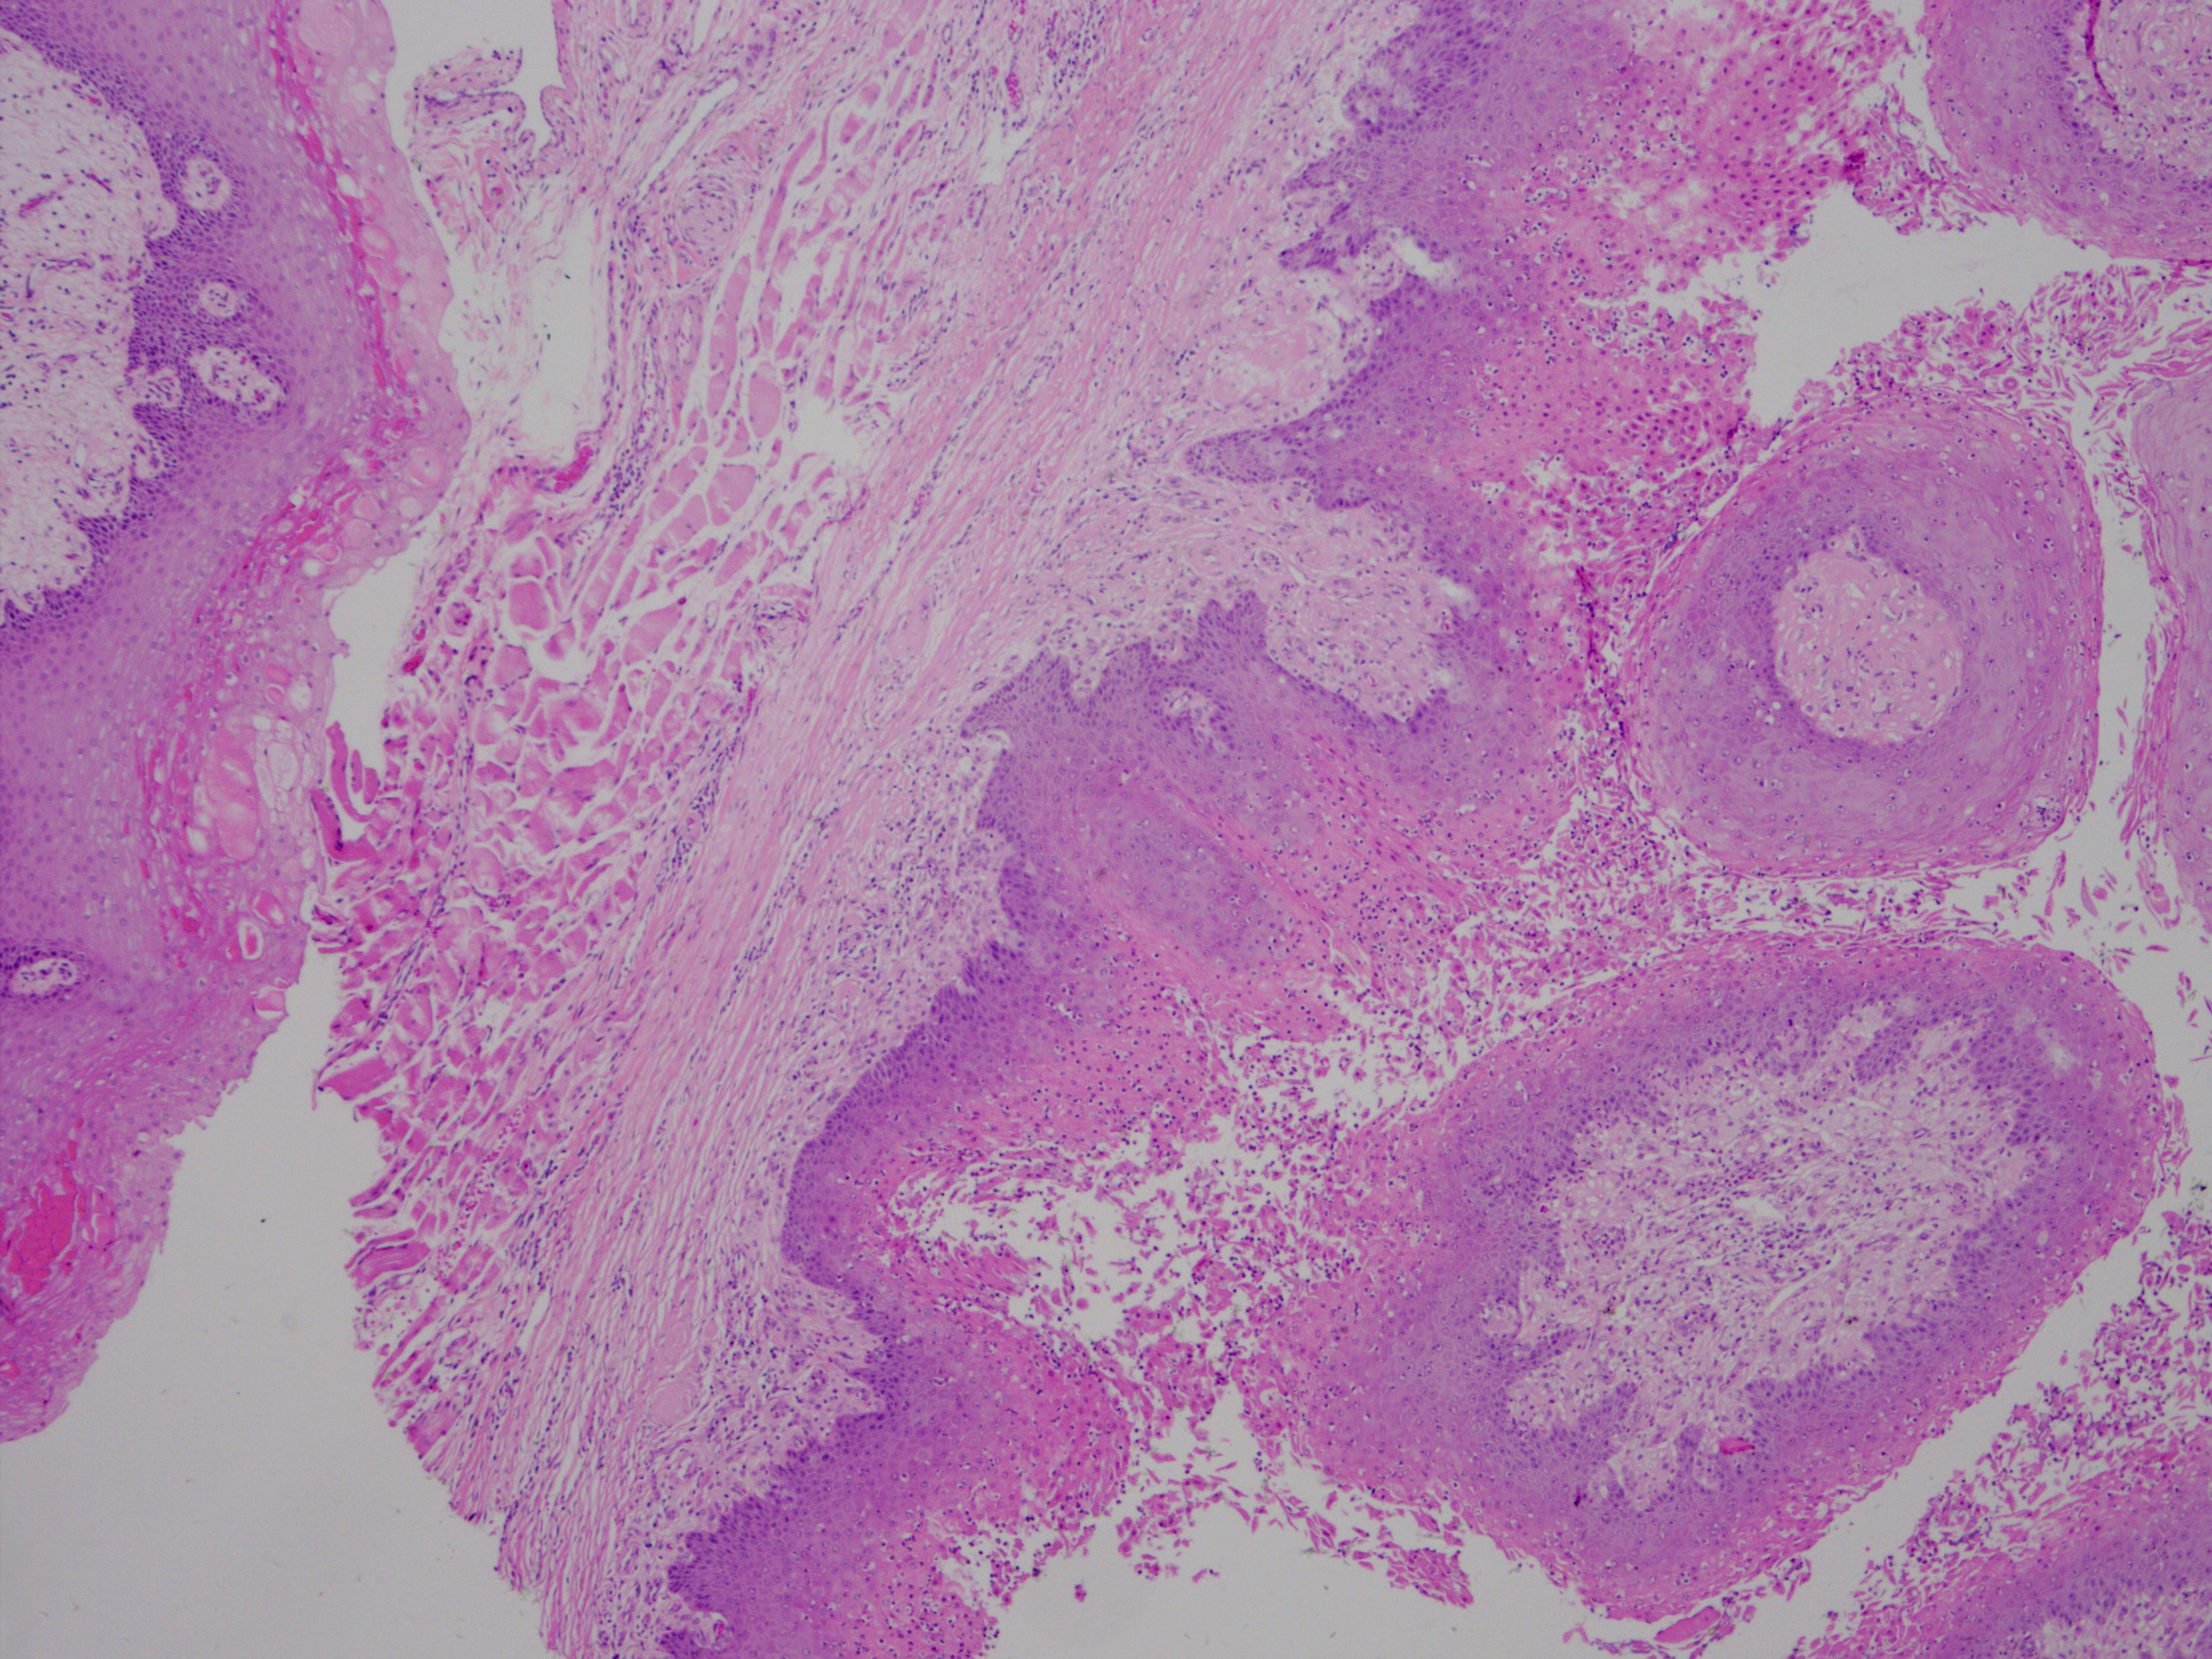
Above: 4x objective.
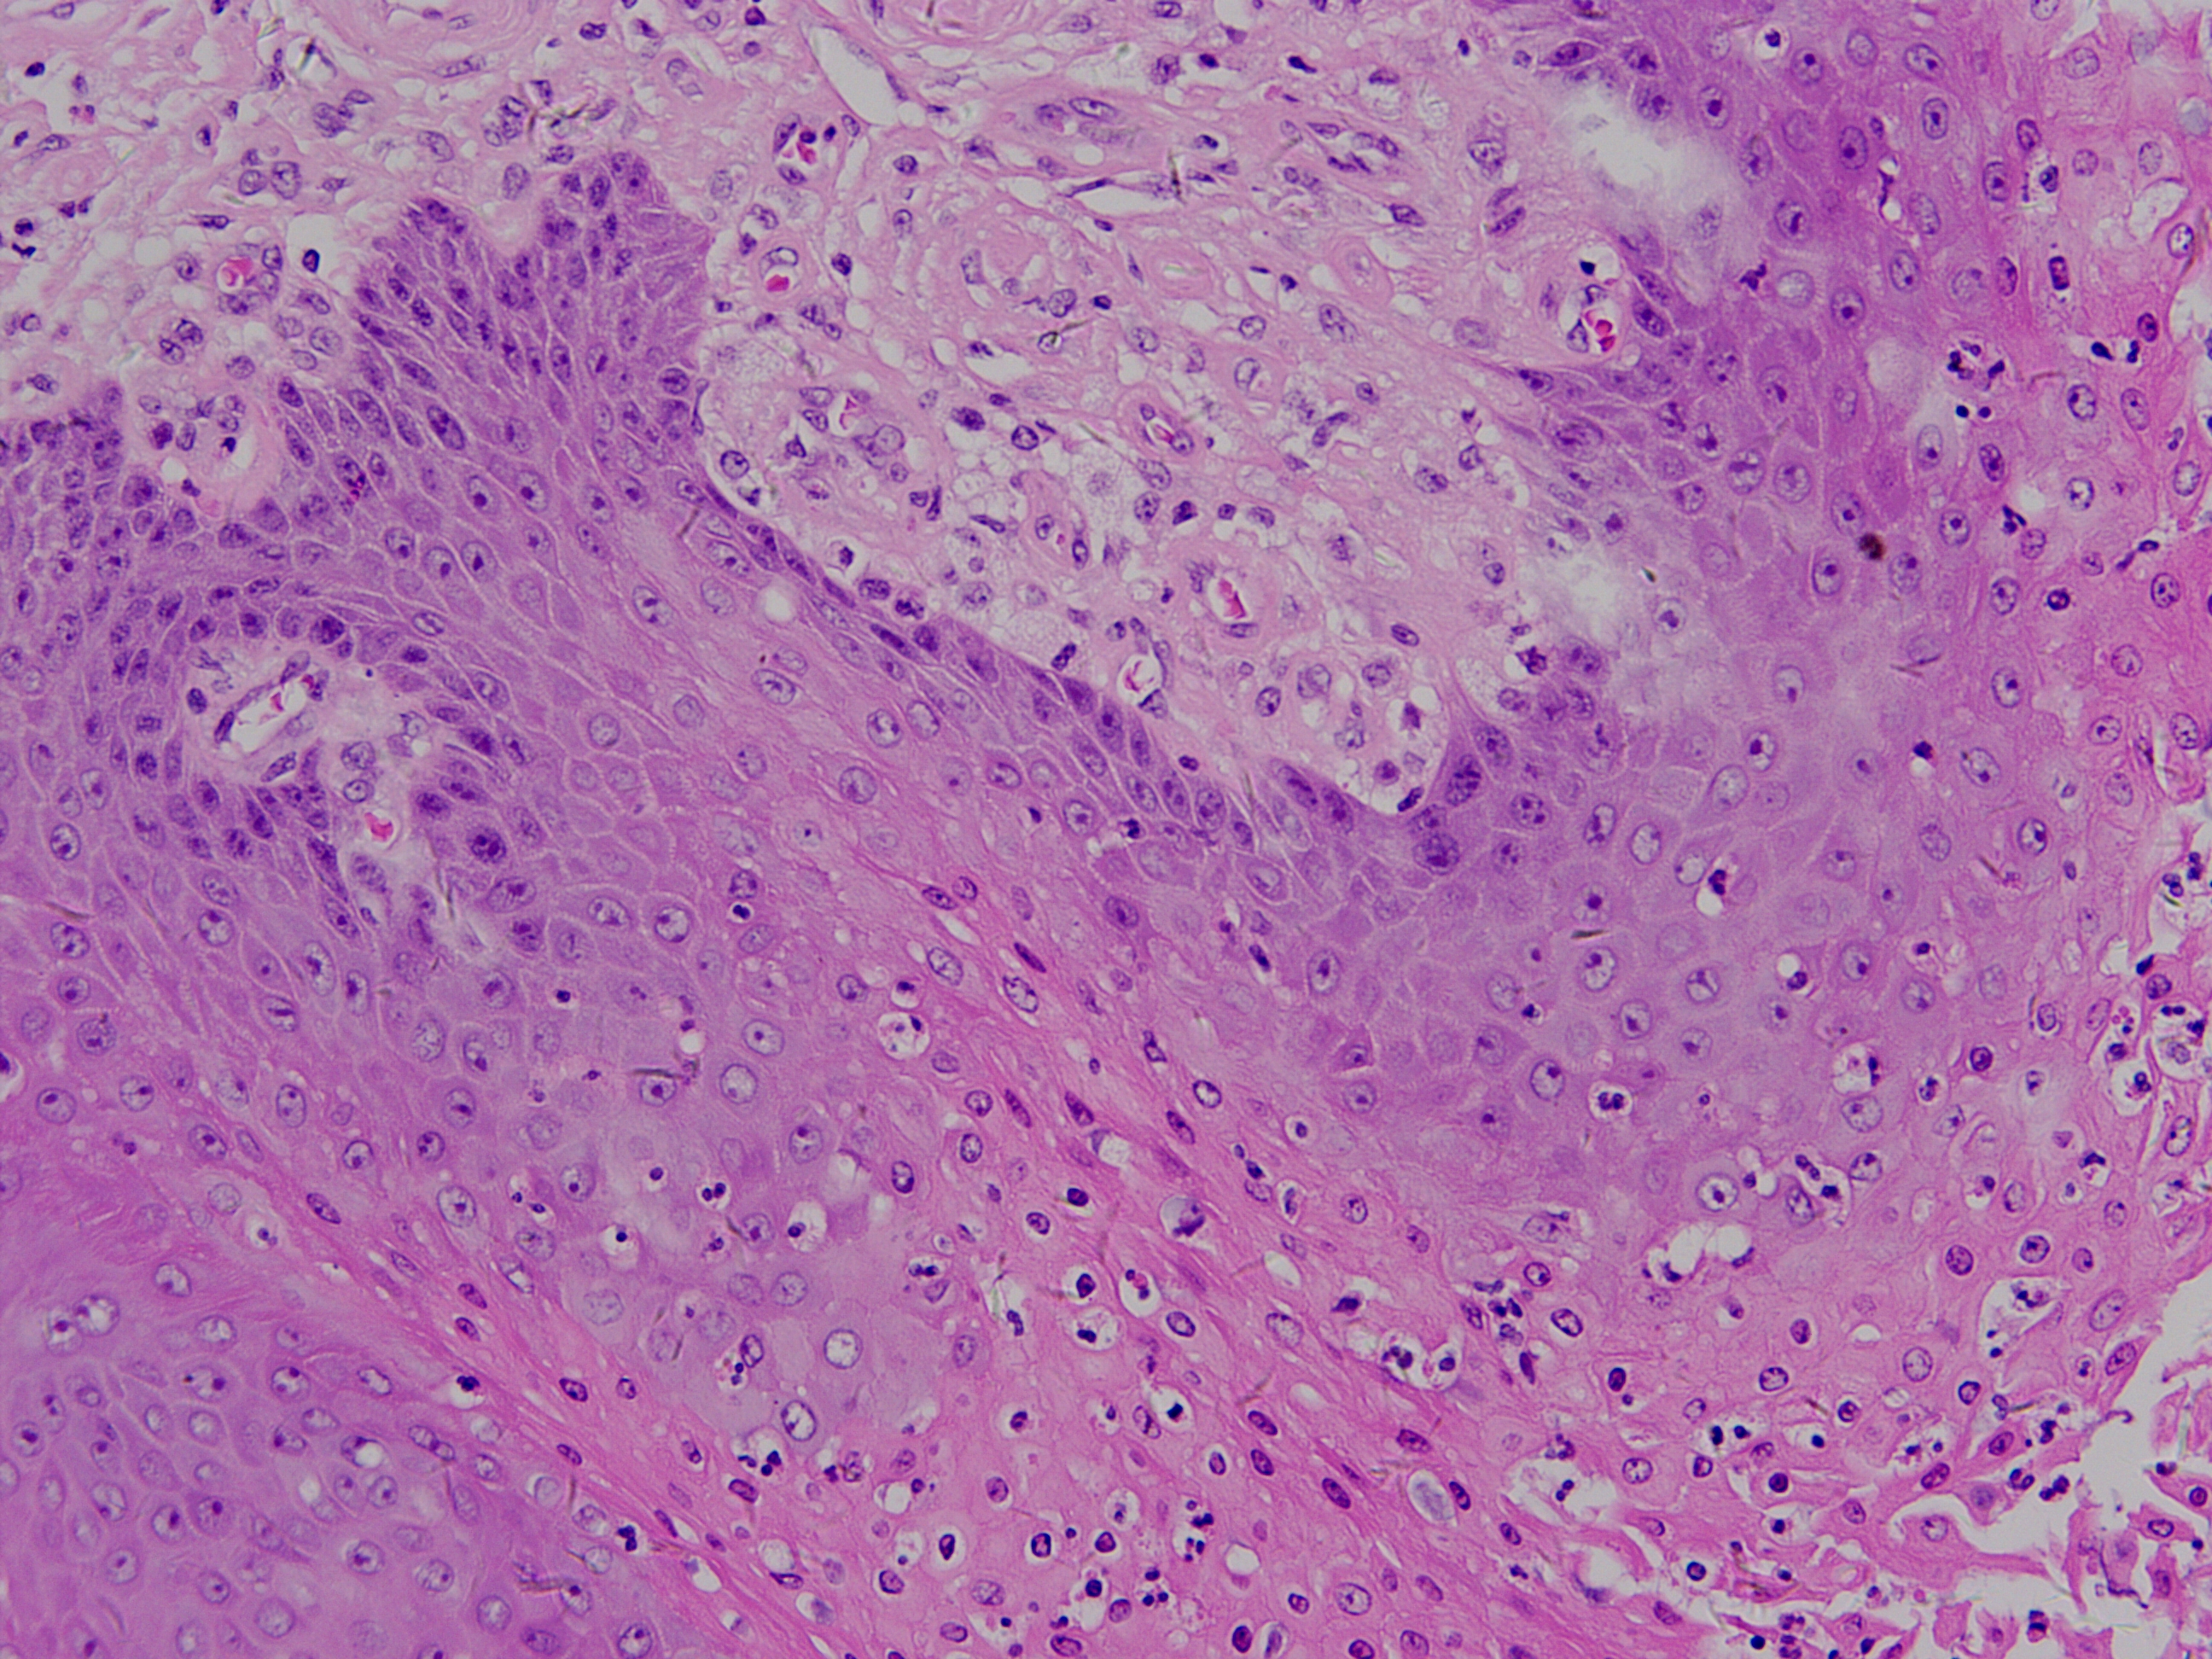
Above: 20x objective.
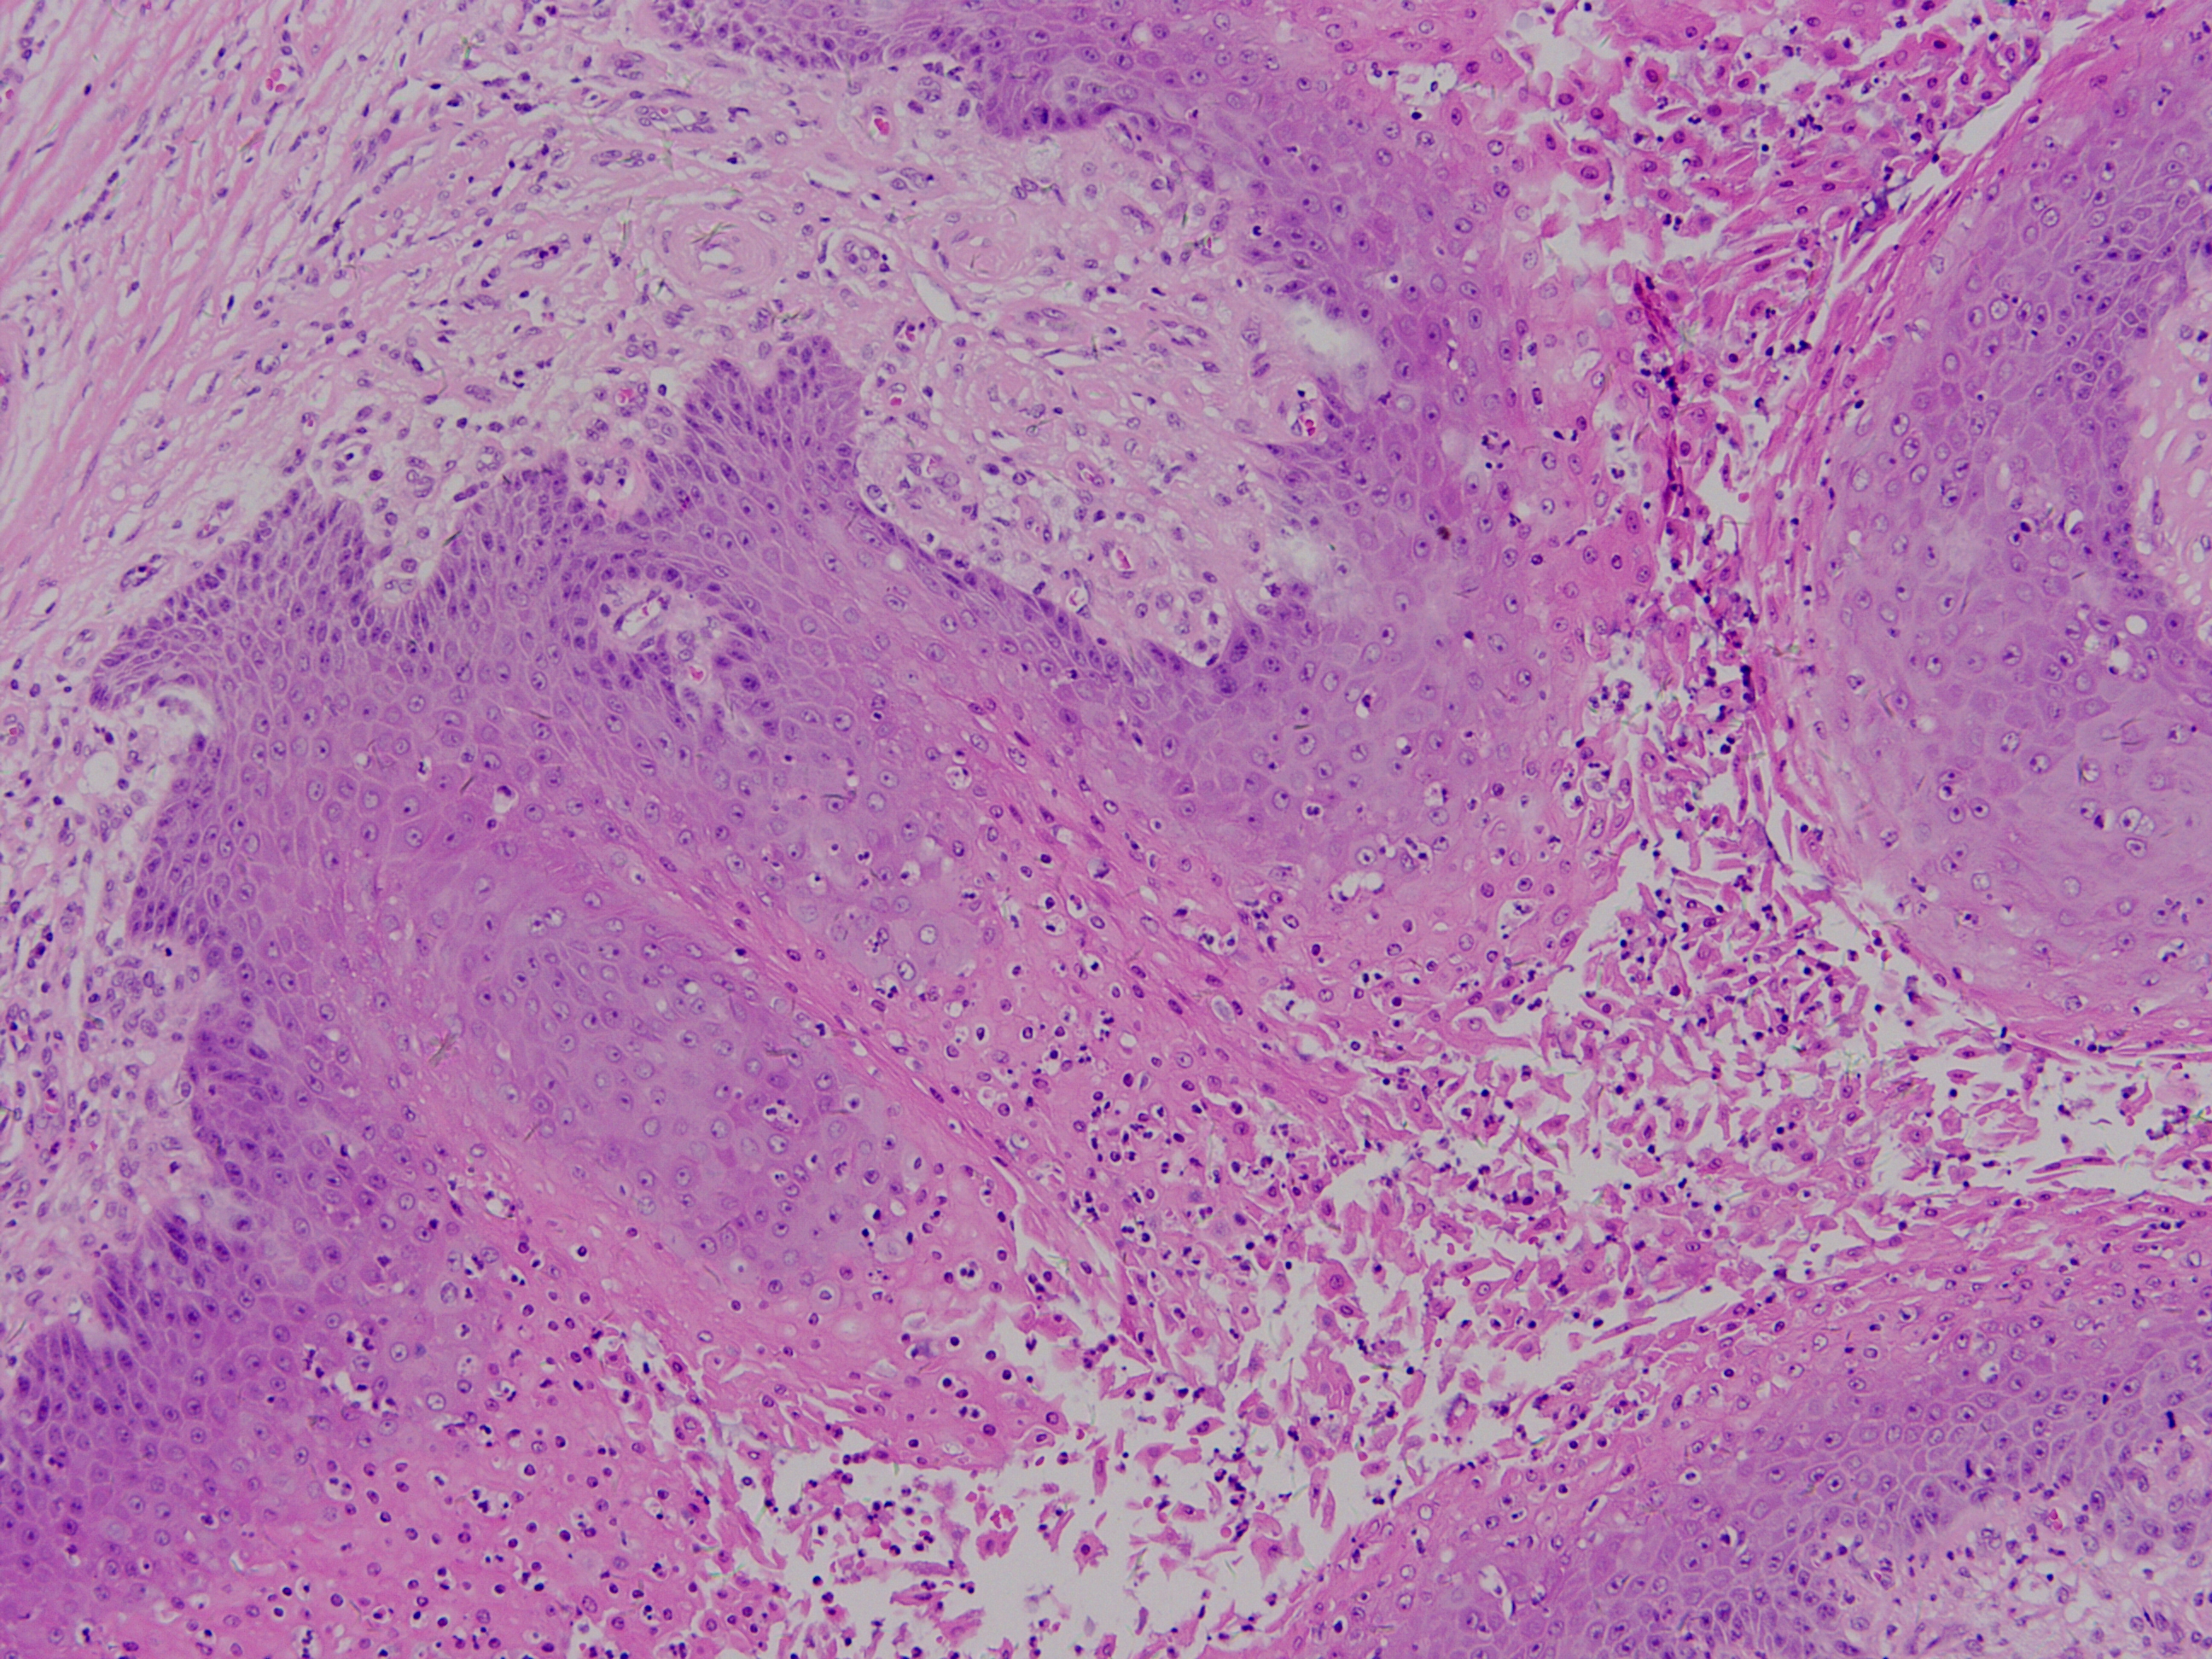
Above: 10x objective.
Hematoxylin and eosin section from the gingiva or jaw, with the tumor photographed through the microscope.
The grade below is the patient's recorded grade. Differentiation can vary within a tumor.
Pathology gave a diagnosis of well differentiated squamous cell carcinoma of the gingiva or jaw.